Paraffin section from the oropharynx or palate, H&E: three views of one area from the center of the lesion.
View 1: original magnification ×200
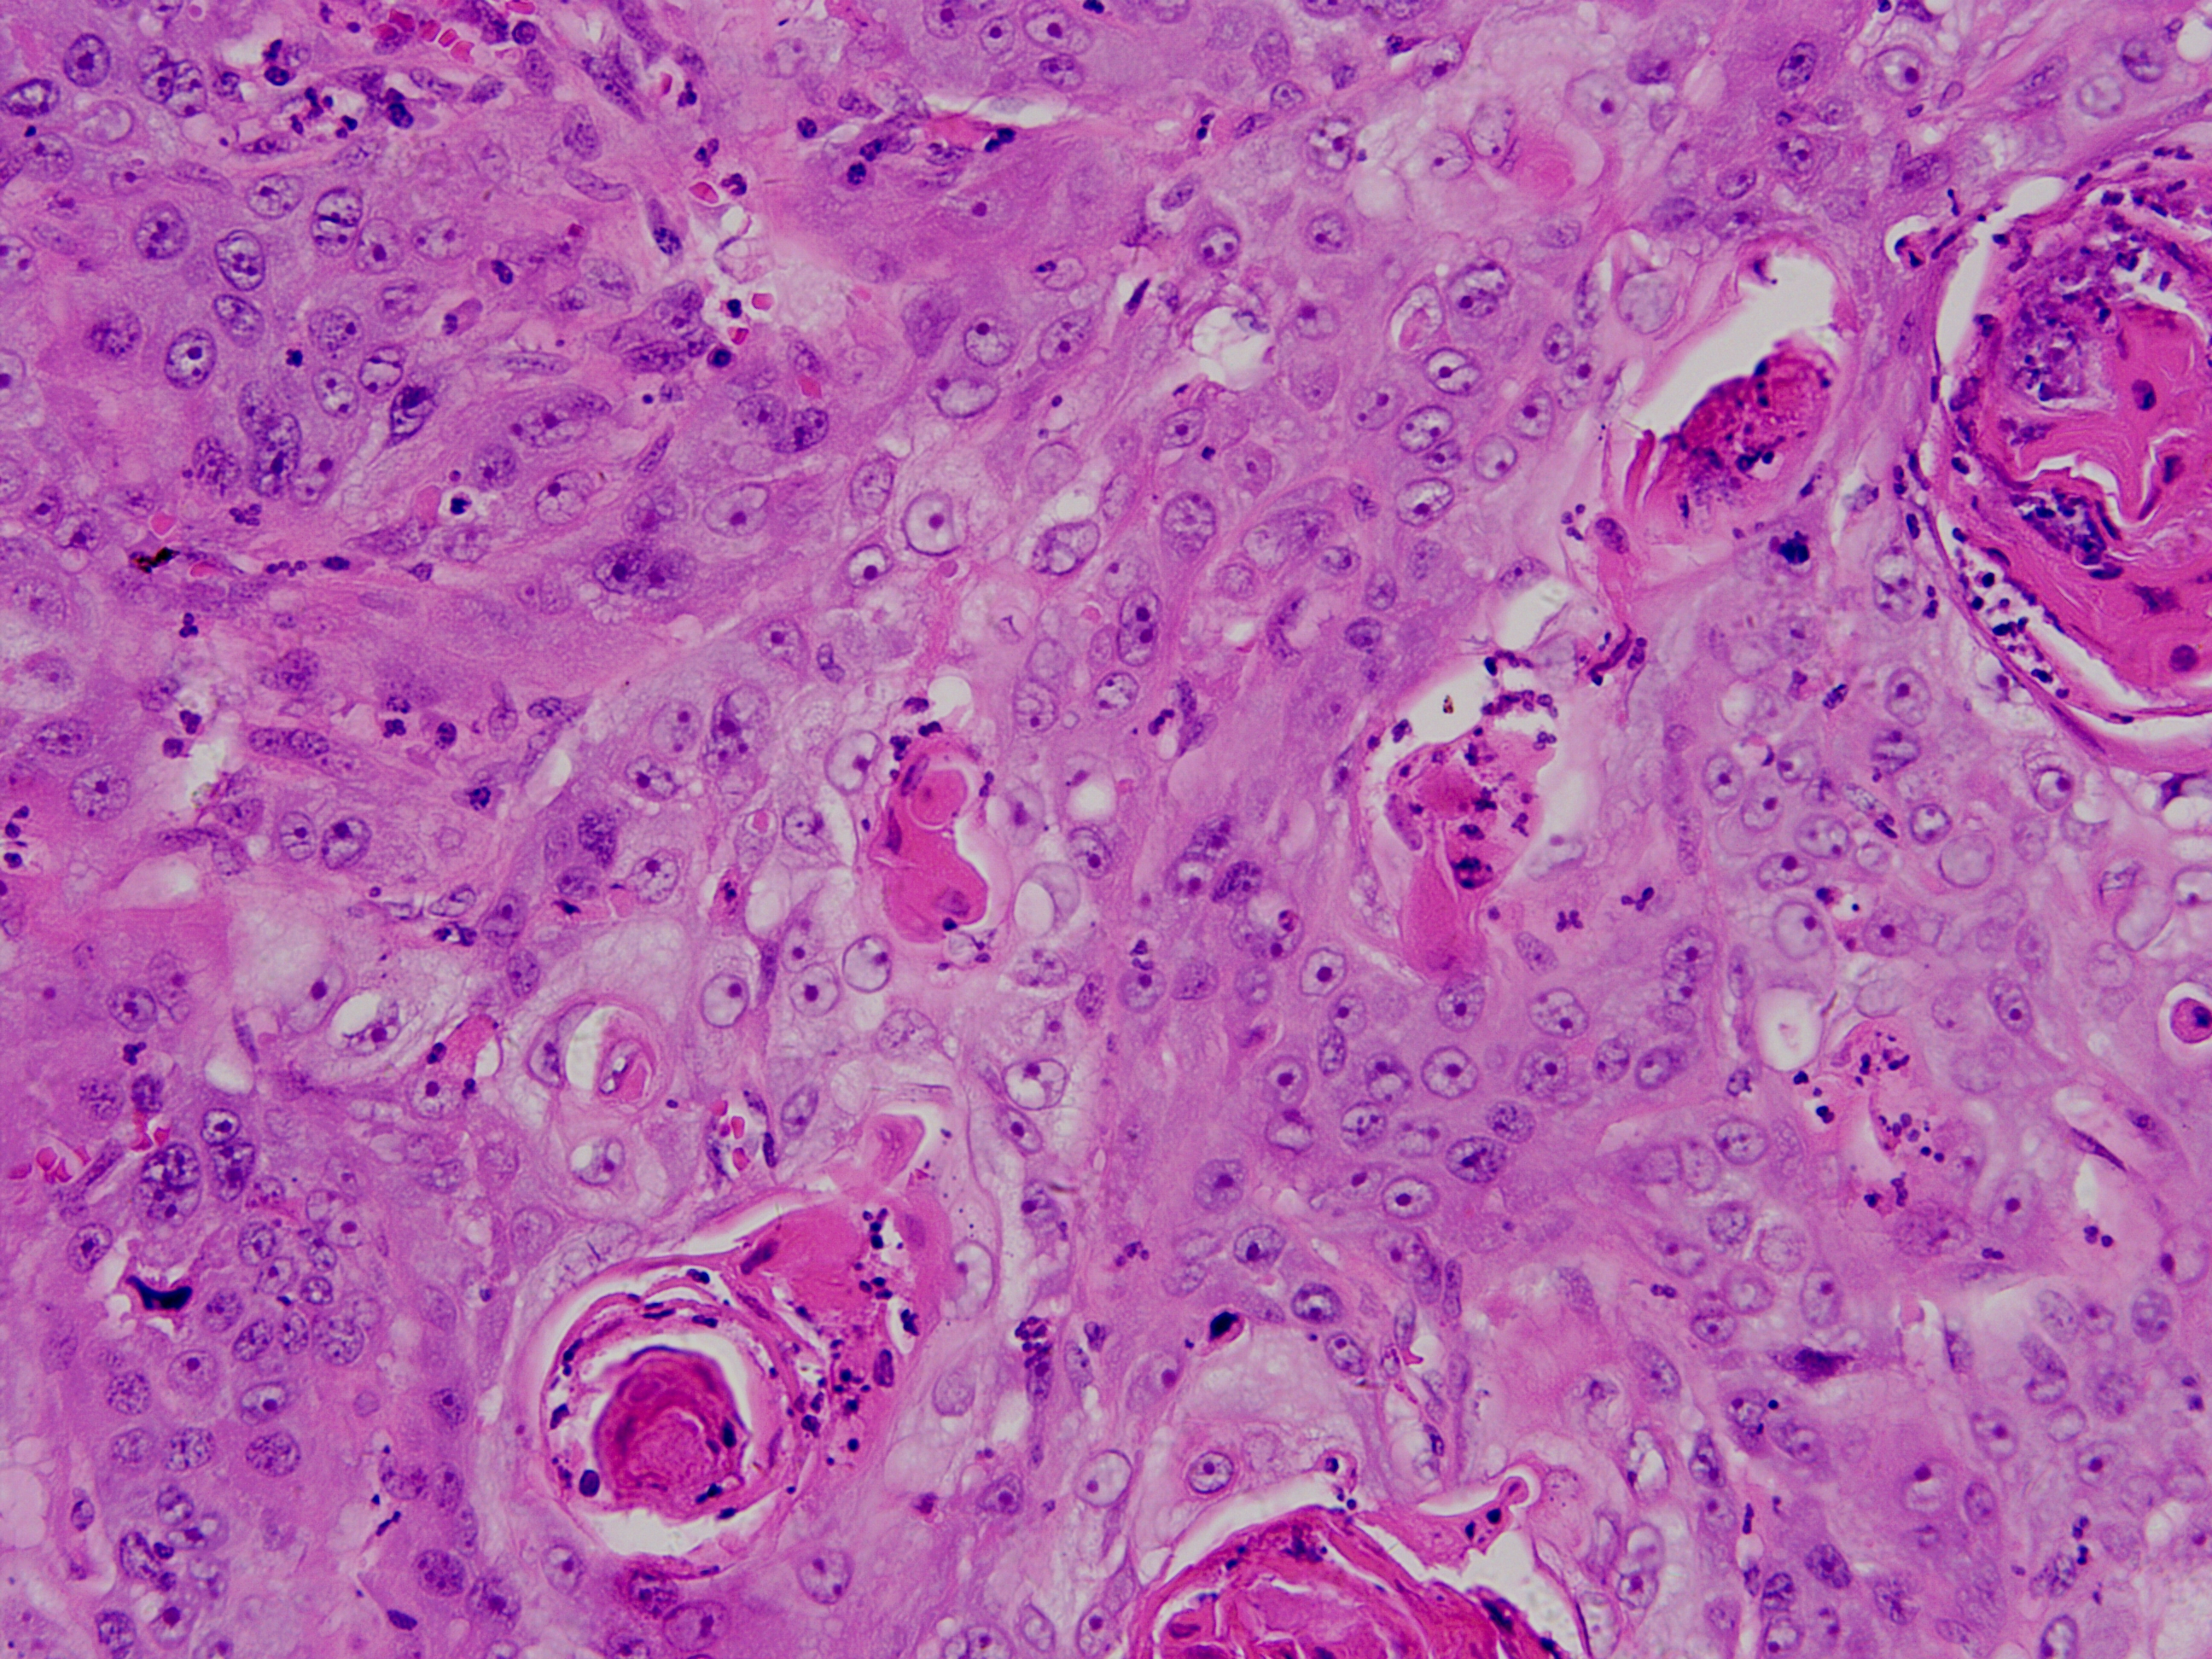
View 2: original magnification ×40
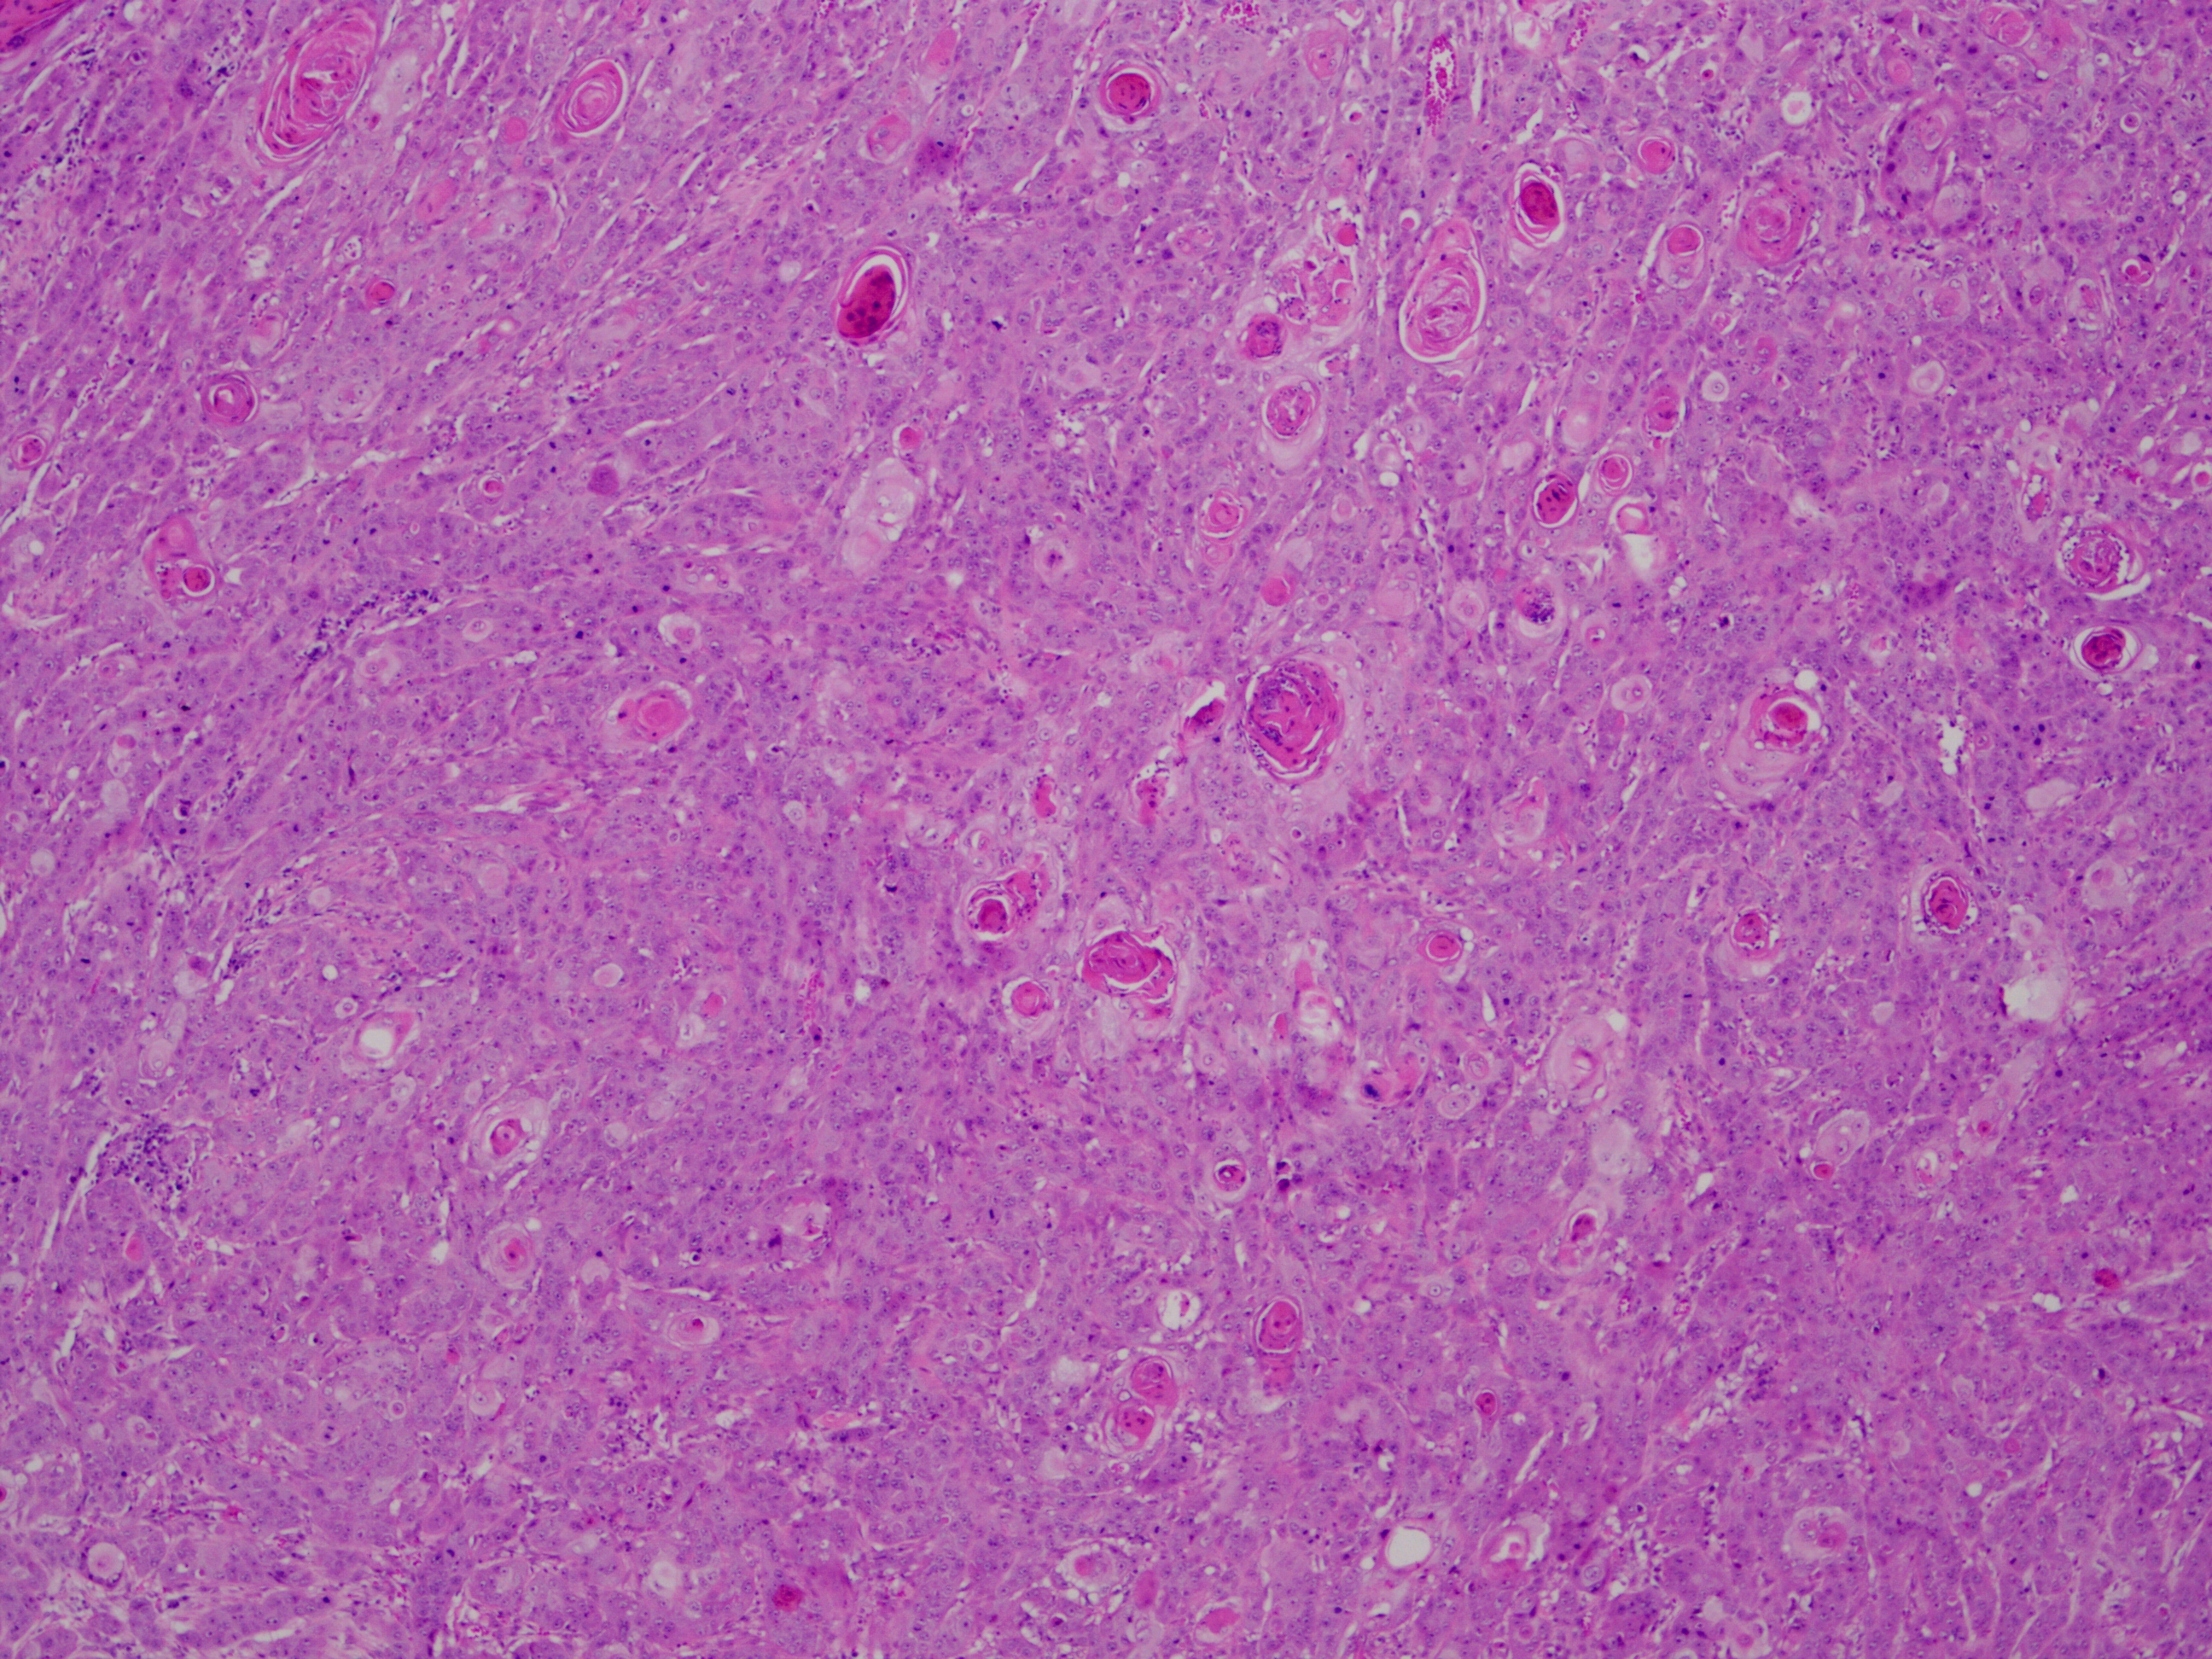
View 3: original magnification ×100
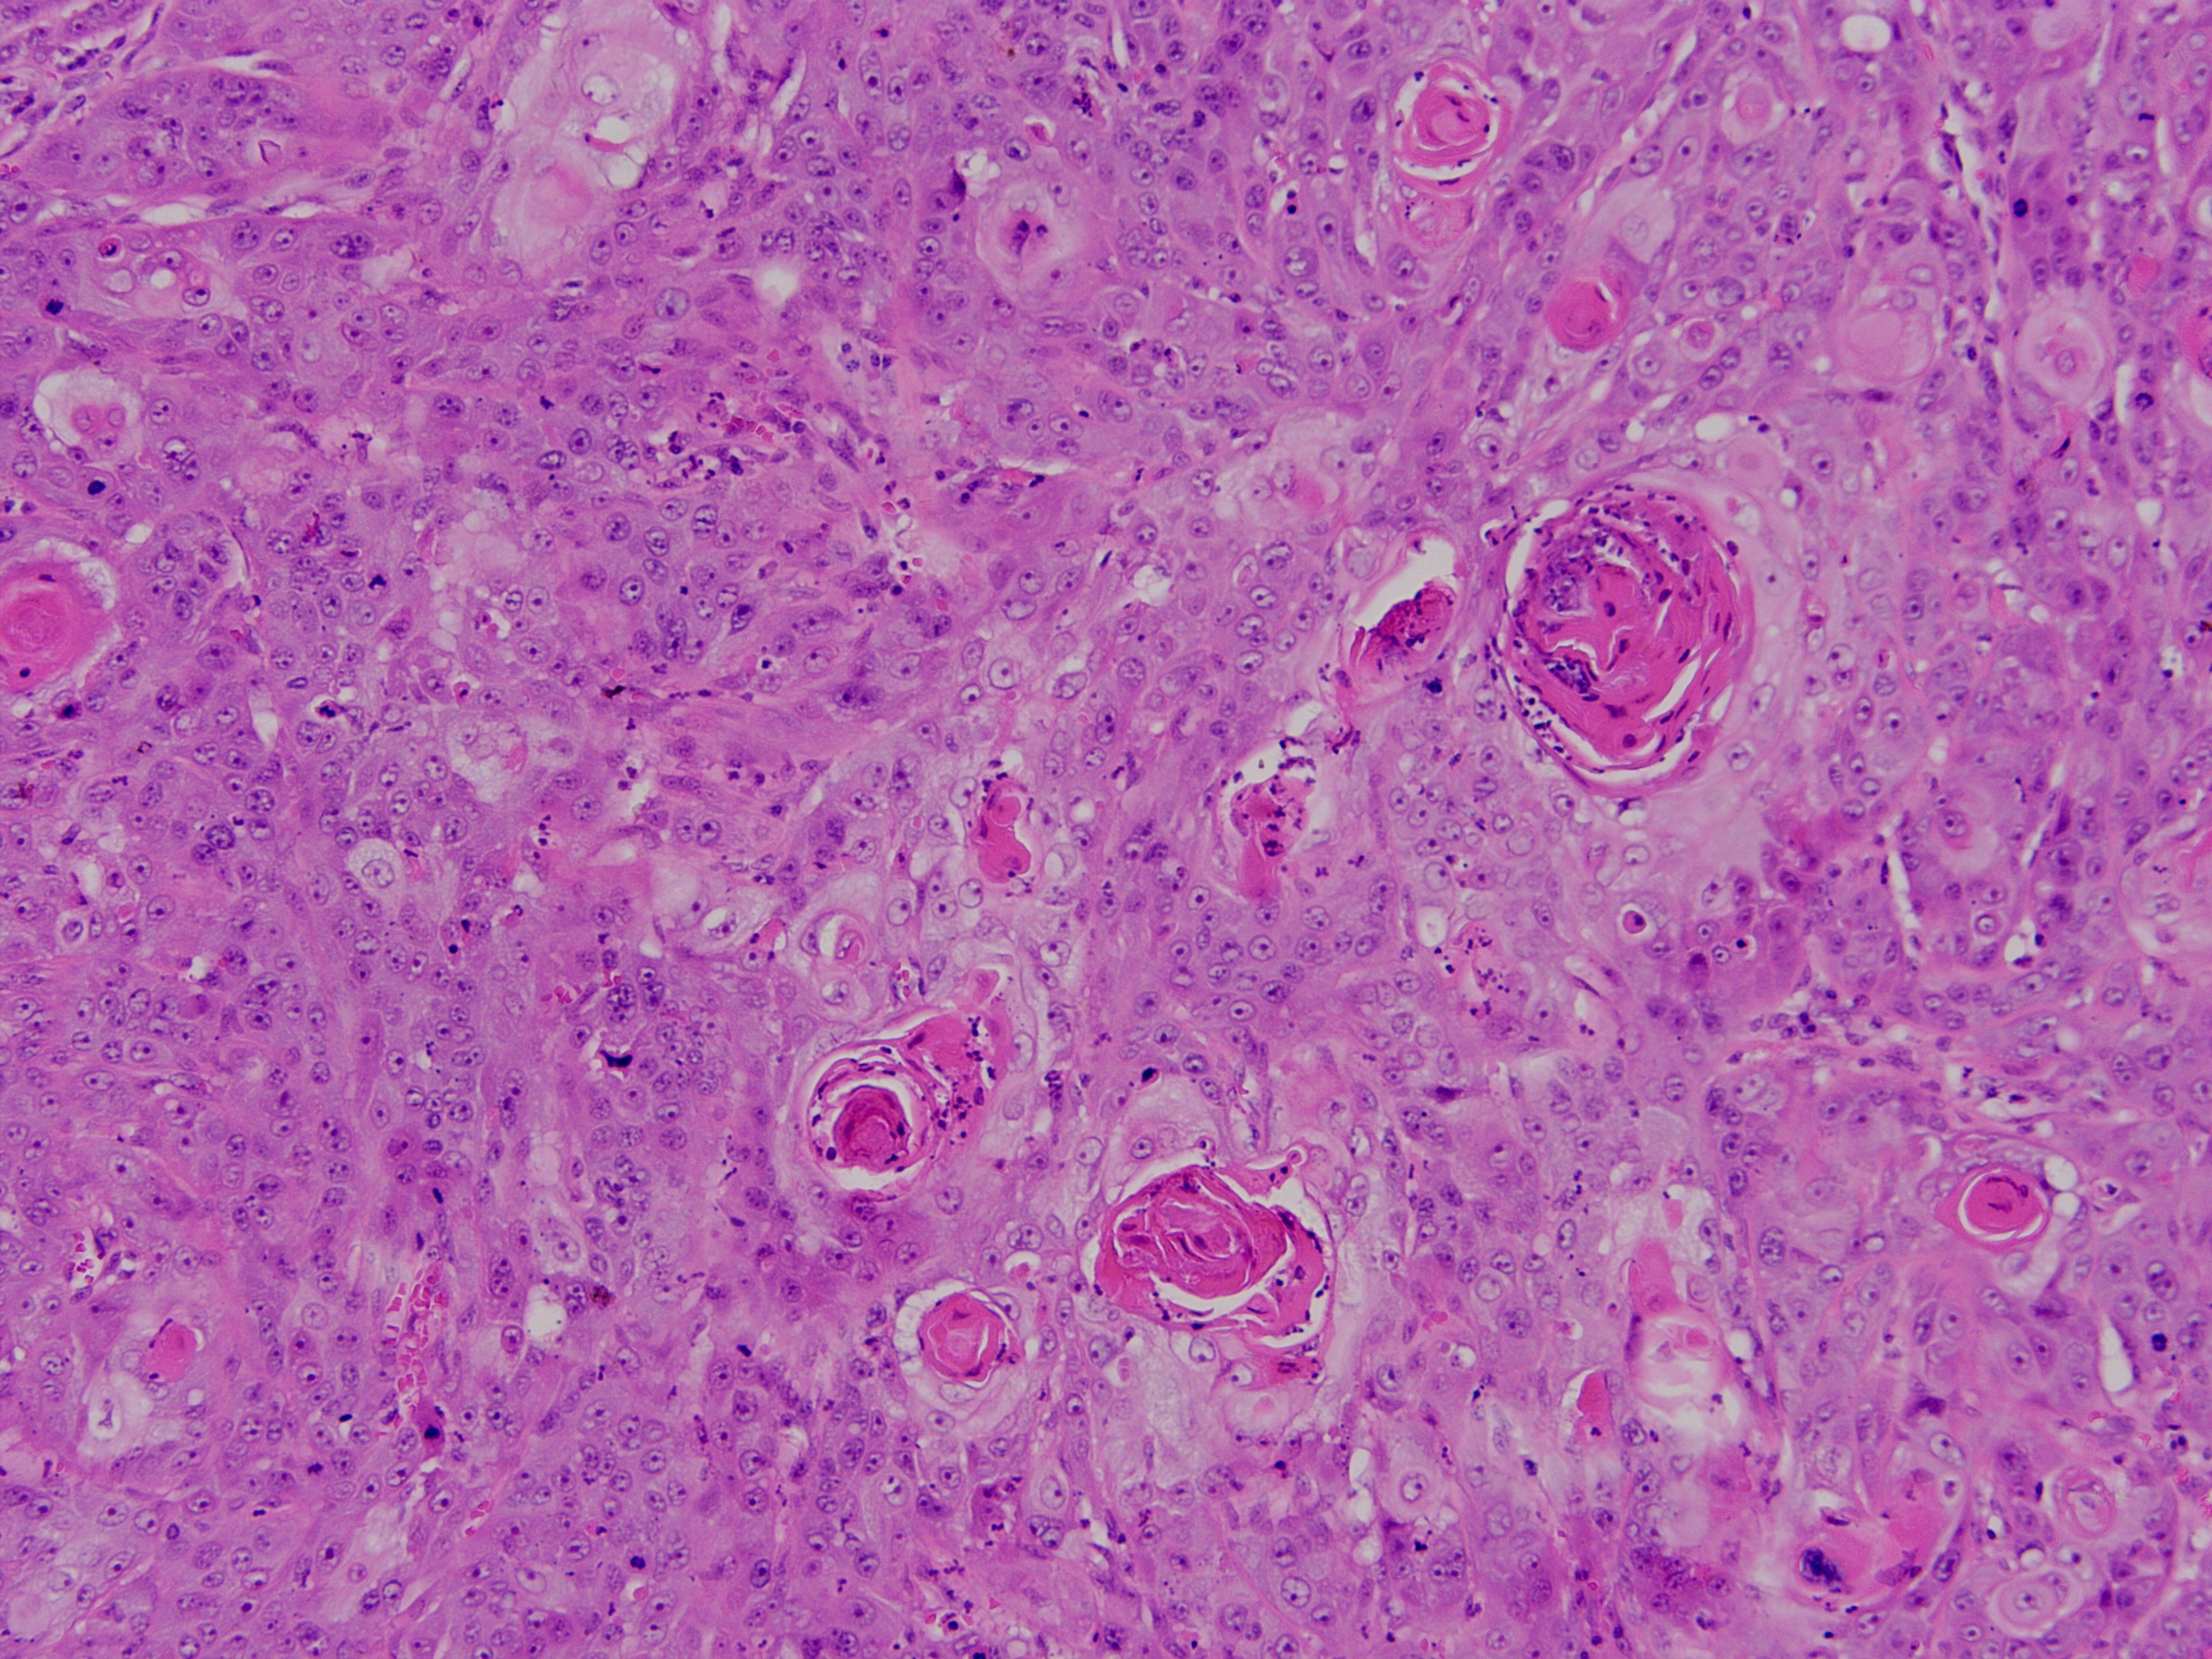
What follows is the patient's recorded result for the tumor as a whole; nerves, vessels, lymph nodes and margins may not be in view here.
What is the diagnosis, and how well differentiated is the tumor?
Squamous cell carcinoma (SCC), poorly differentiated.
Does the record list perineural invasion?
No.
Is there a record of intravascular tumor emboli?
No.
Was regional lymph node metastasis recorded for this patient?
Yes, this was recorded.
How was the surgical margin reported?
Clear of tumor.